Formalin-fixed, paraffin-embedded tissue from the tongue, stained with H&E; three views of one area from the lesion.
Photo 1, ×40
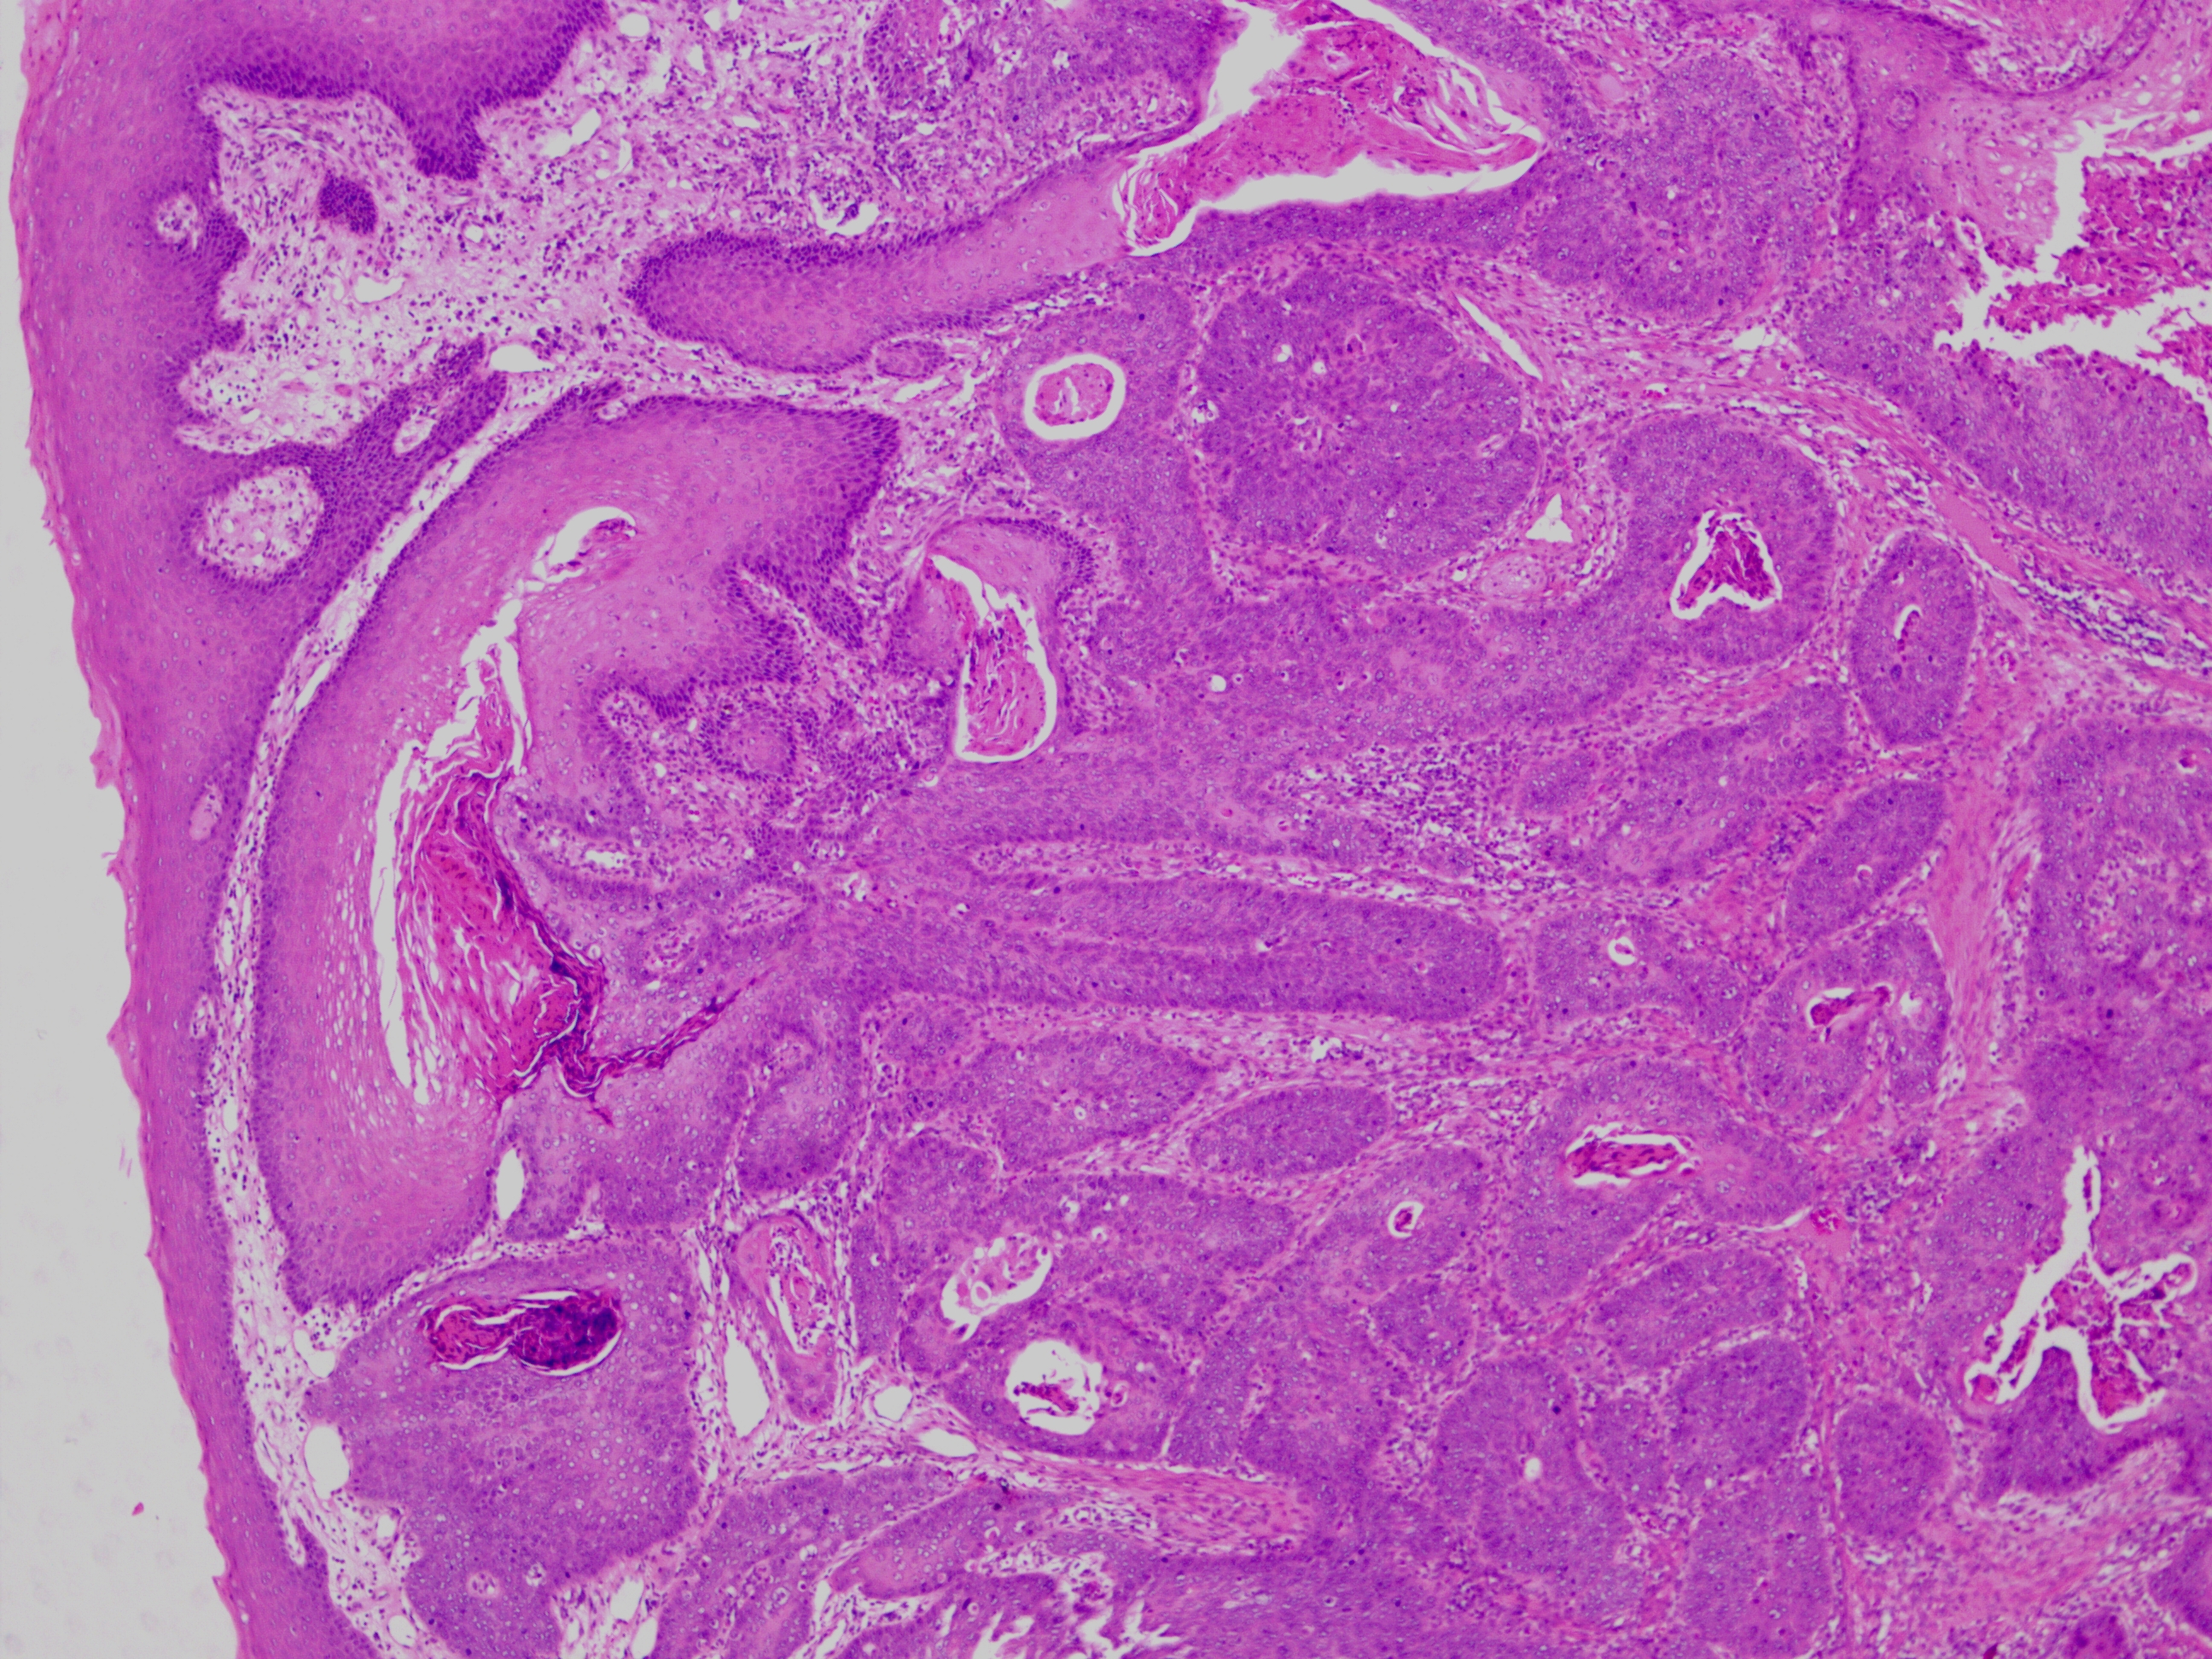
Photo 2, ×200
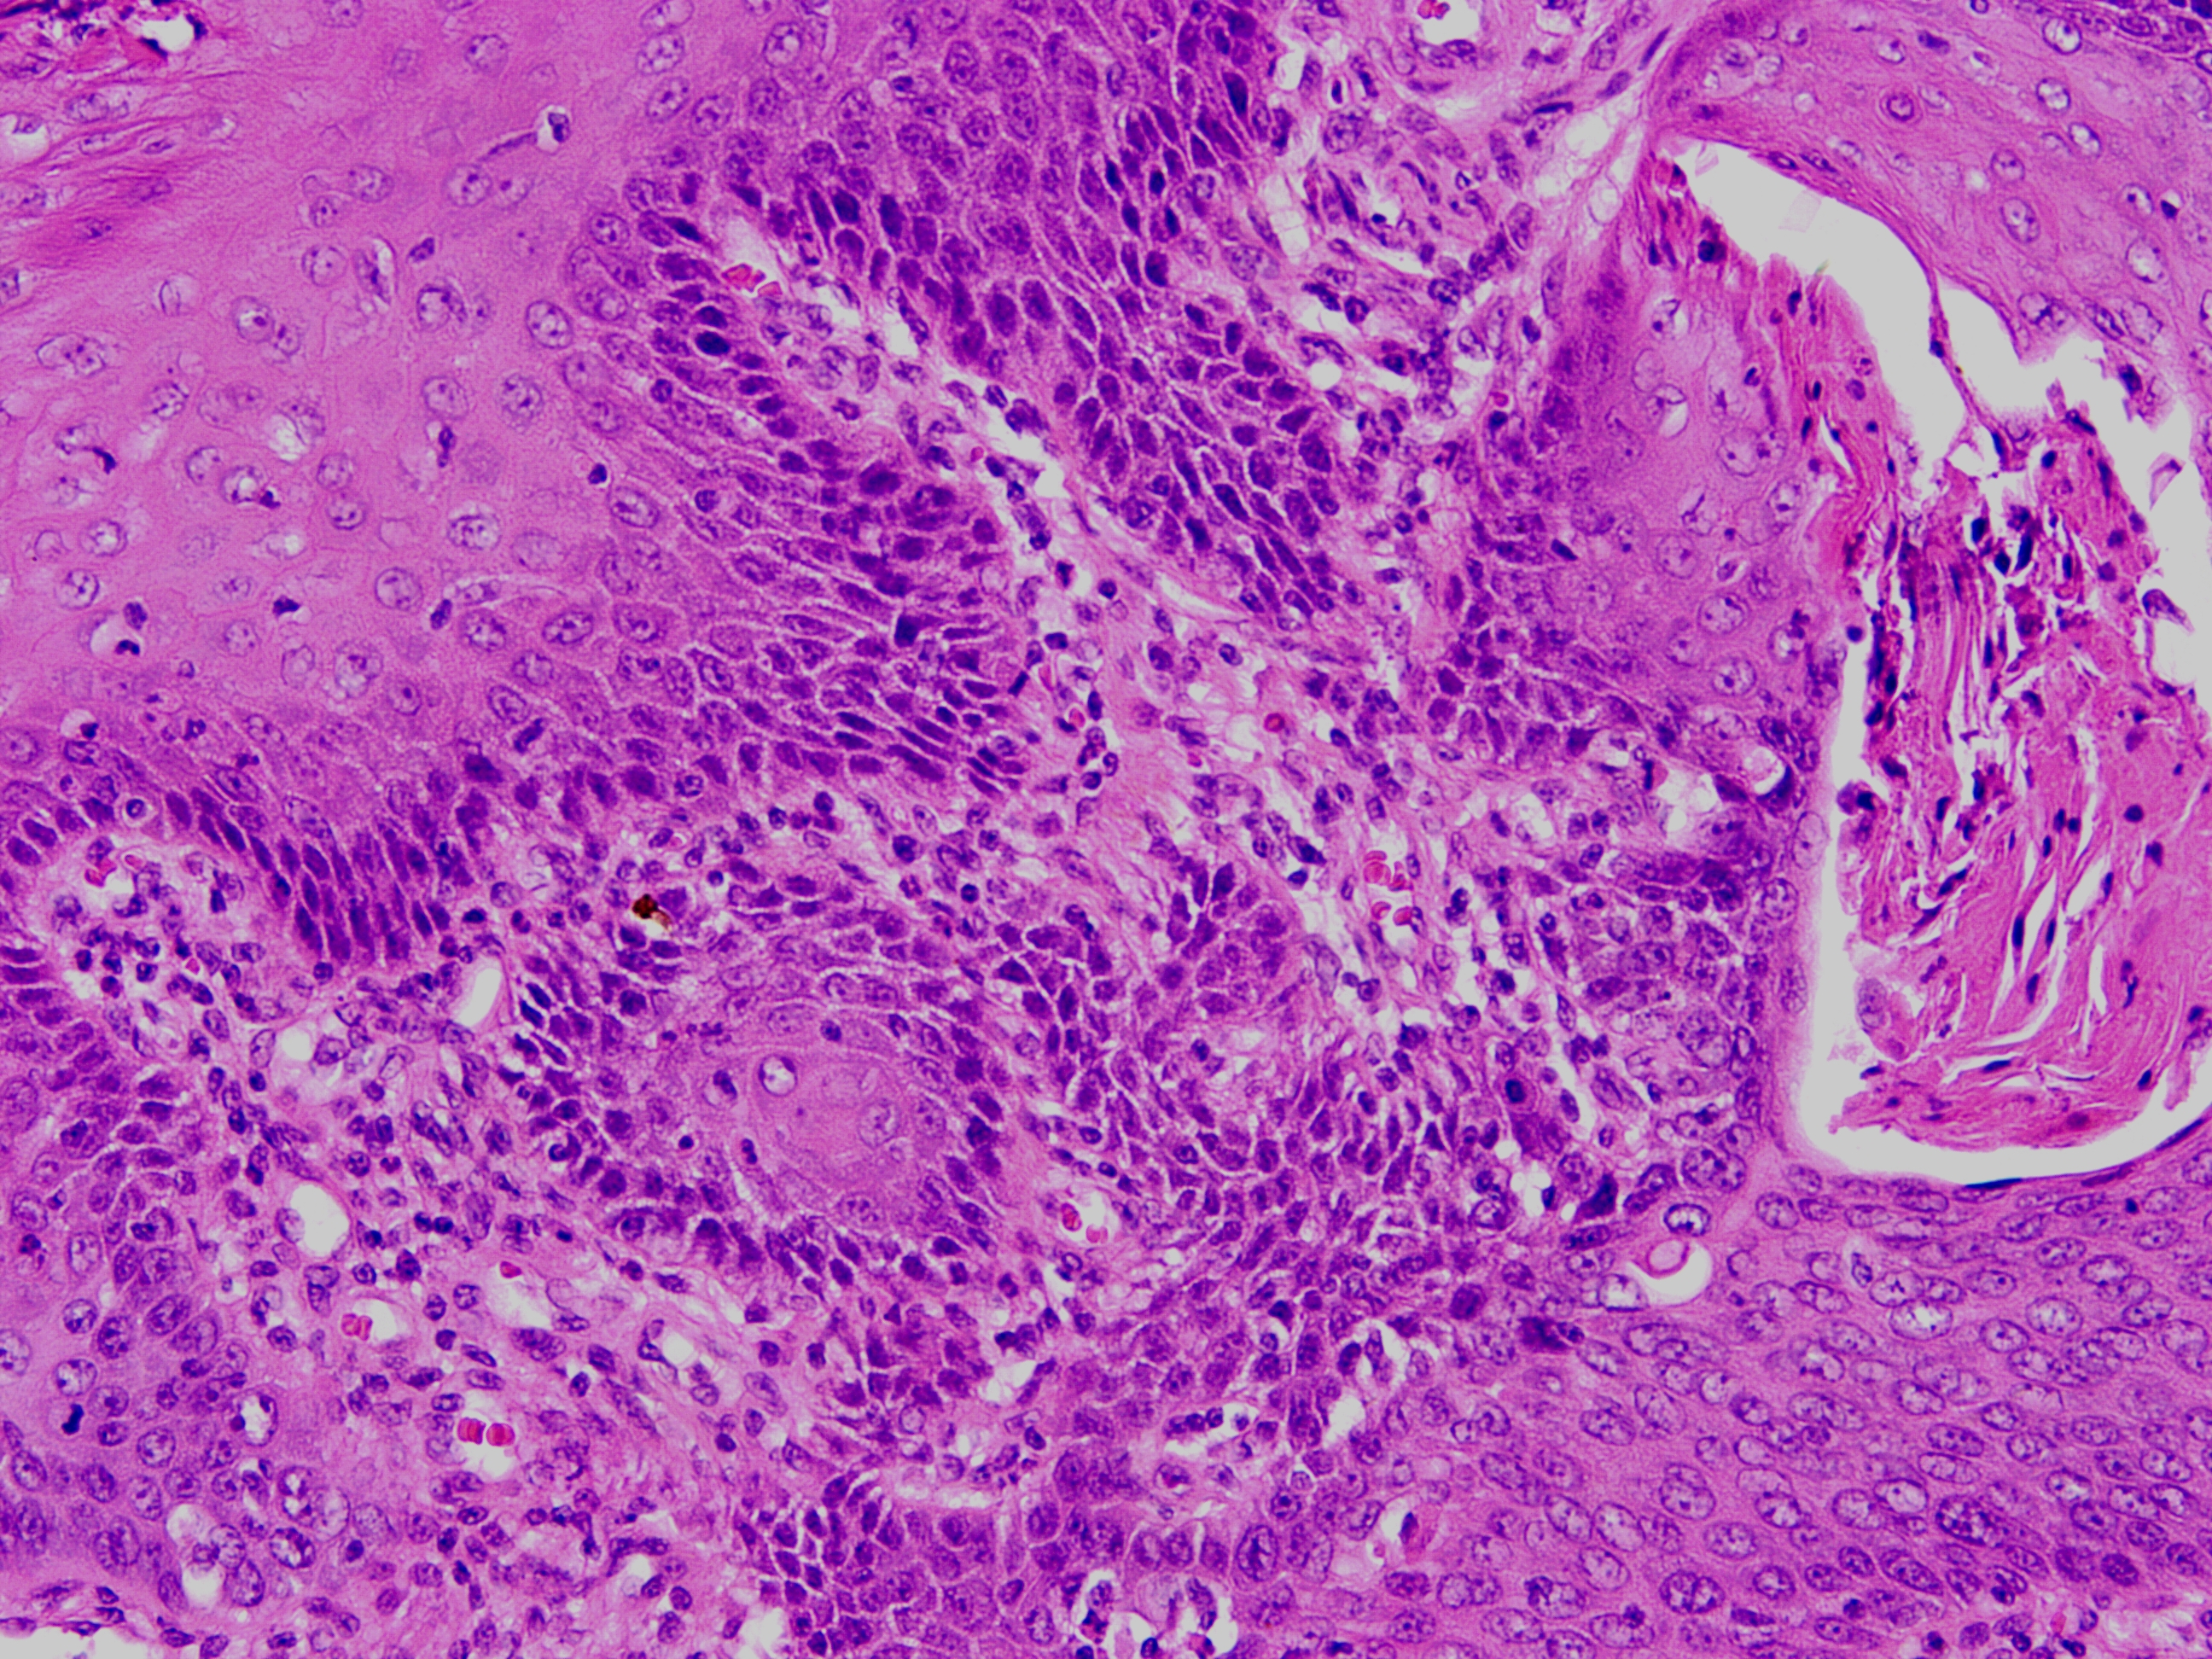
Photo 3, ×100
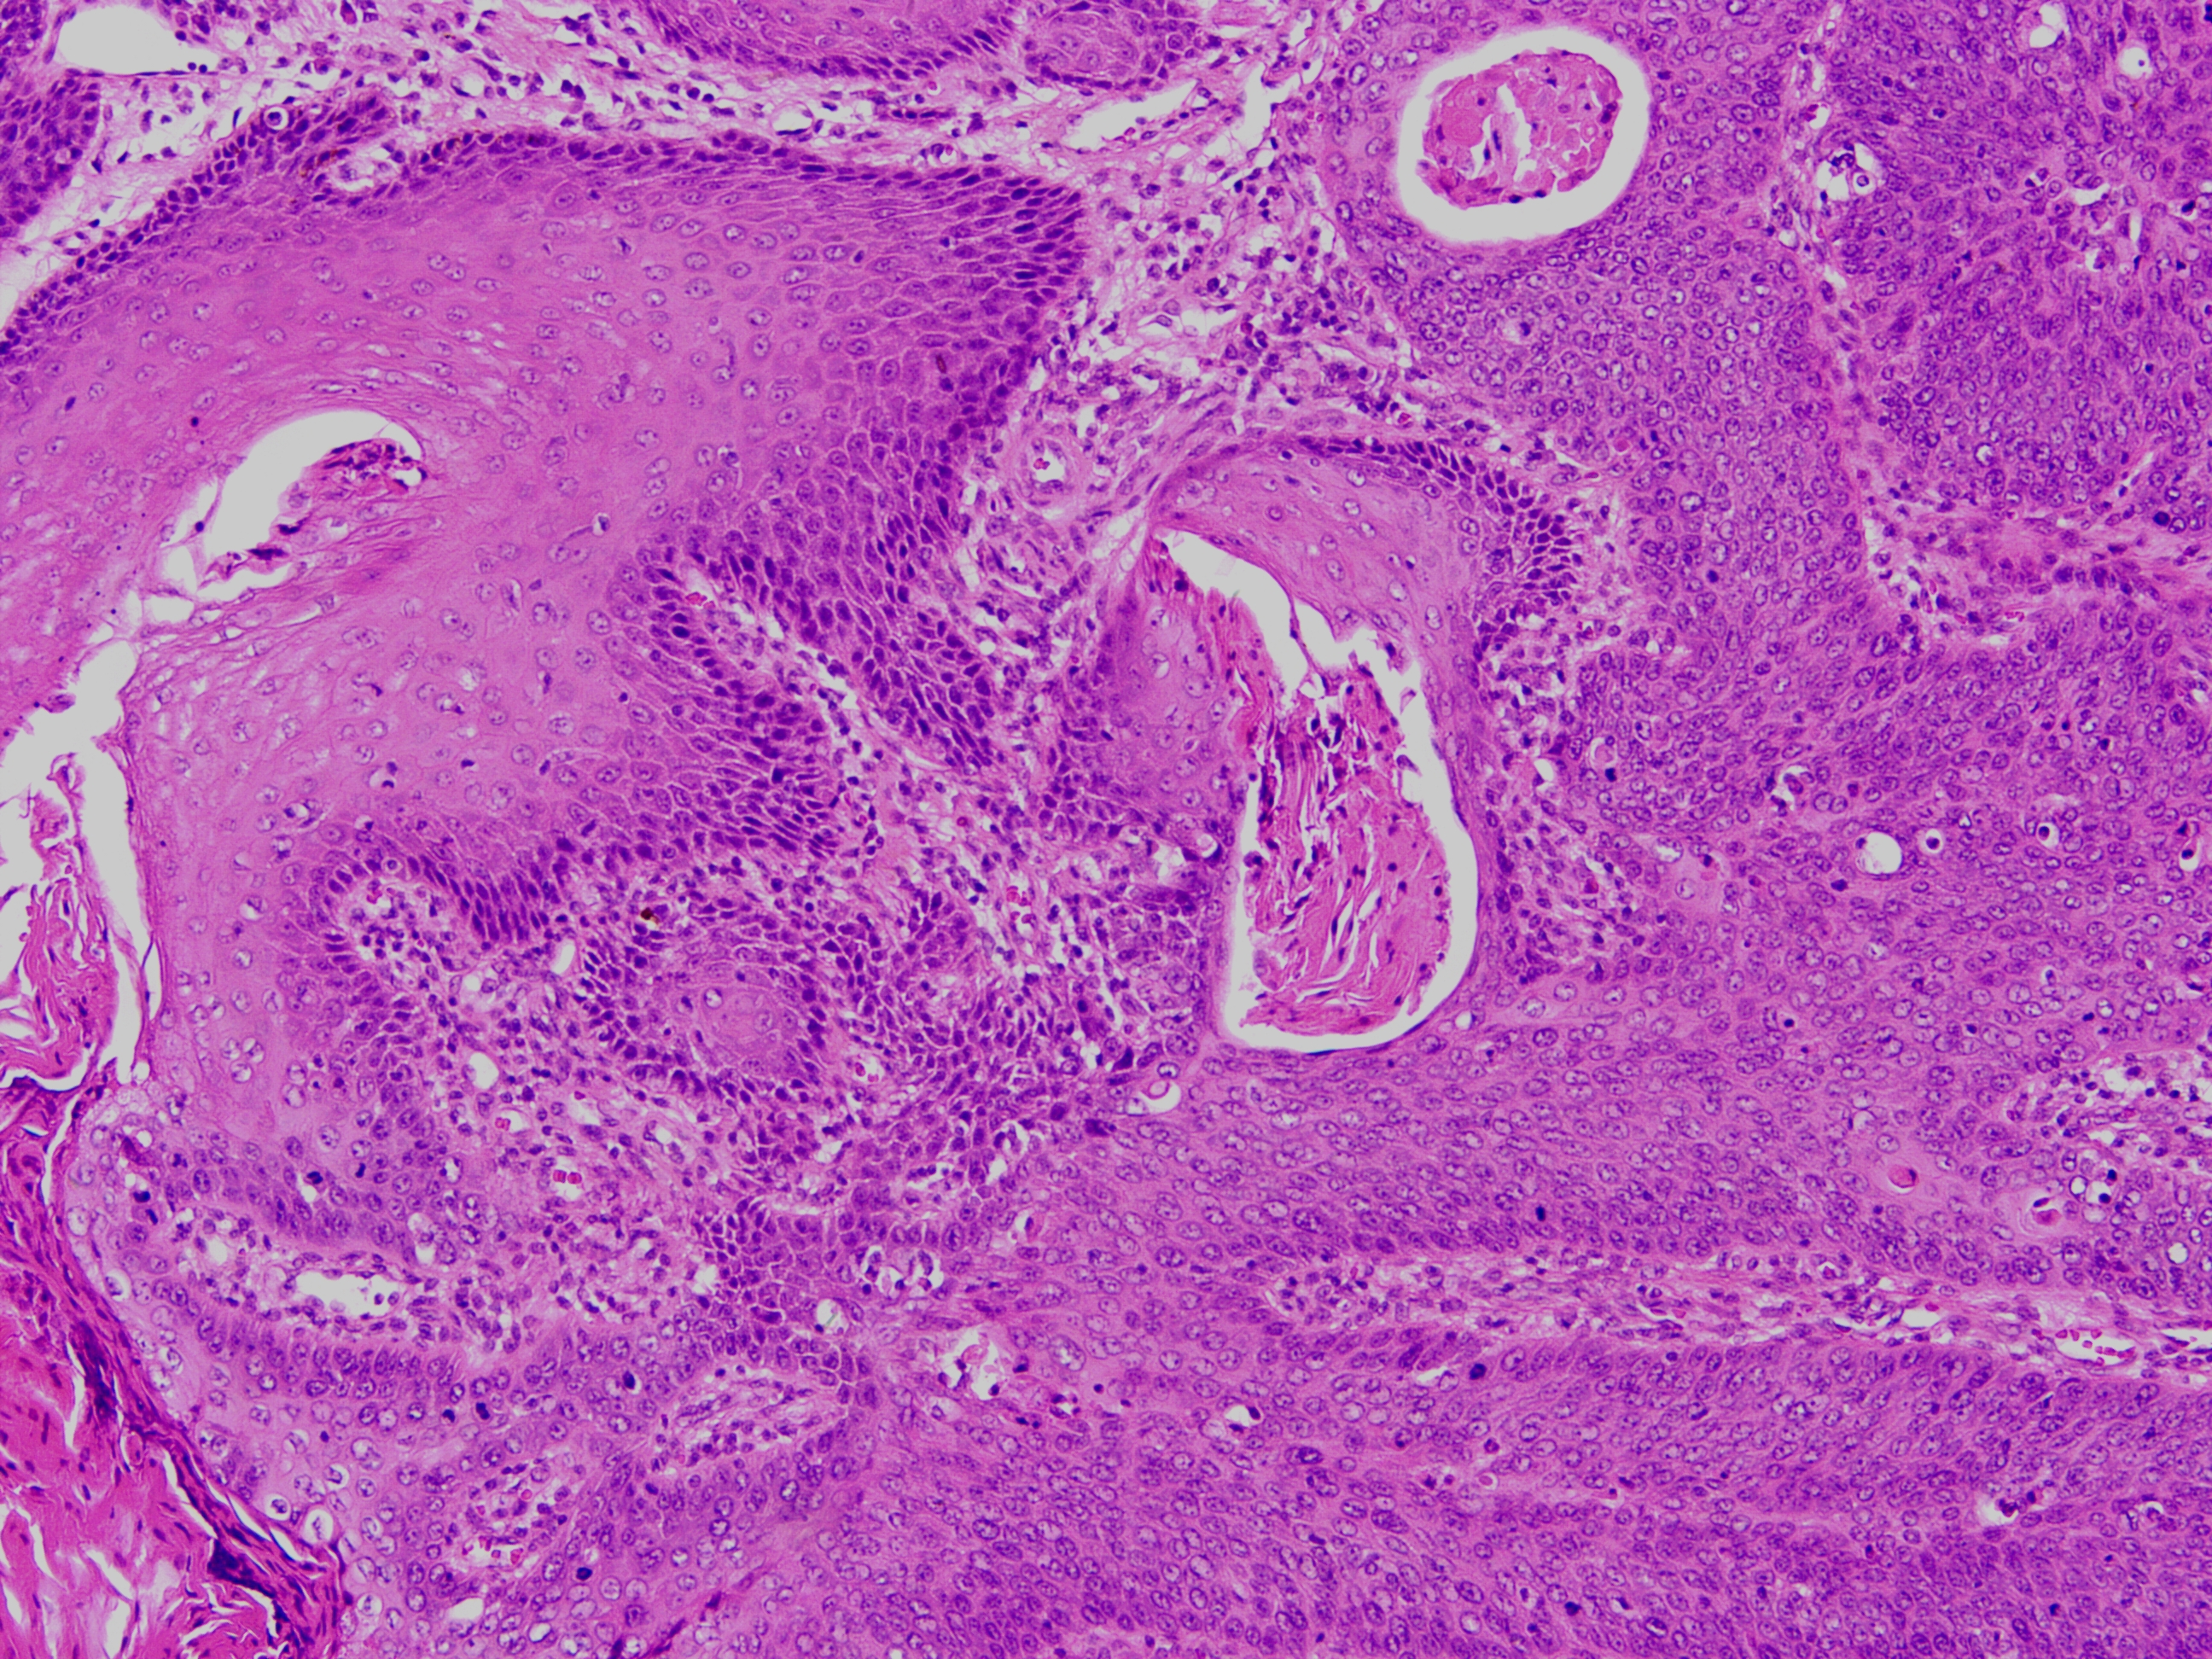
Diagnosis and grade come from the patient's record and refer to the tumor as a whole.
Pathology gave a diagnosis of moderately differentiated oral squamous cell carcinoma.